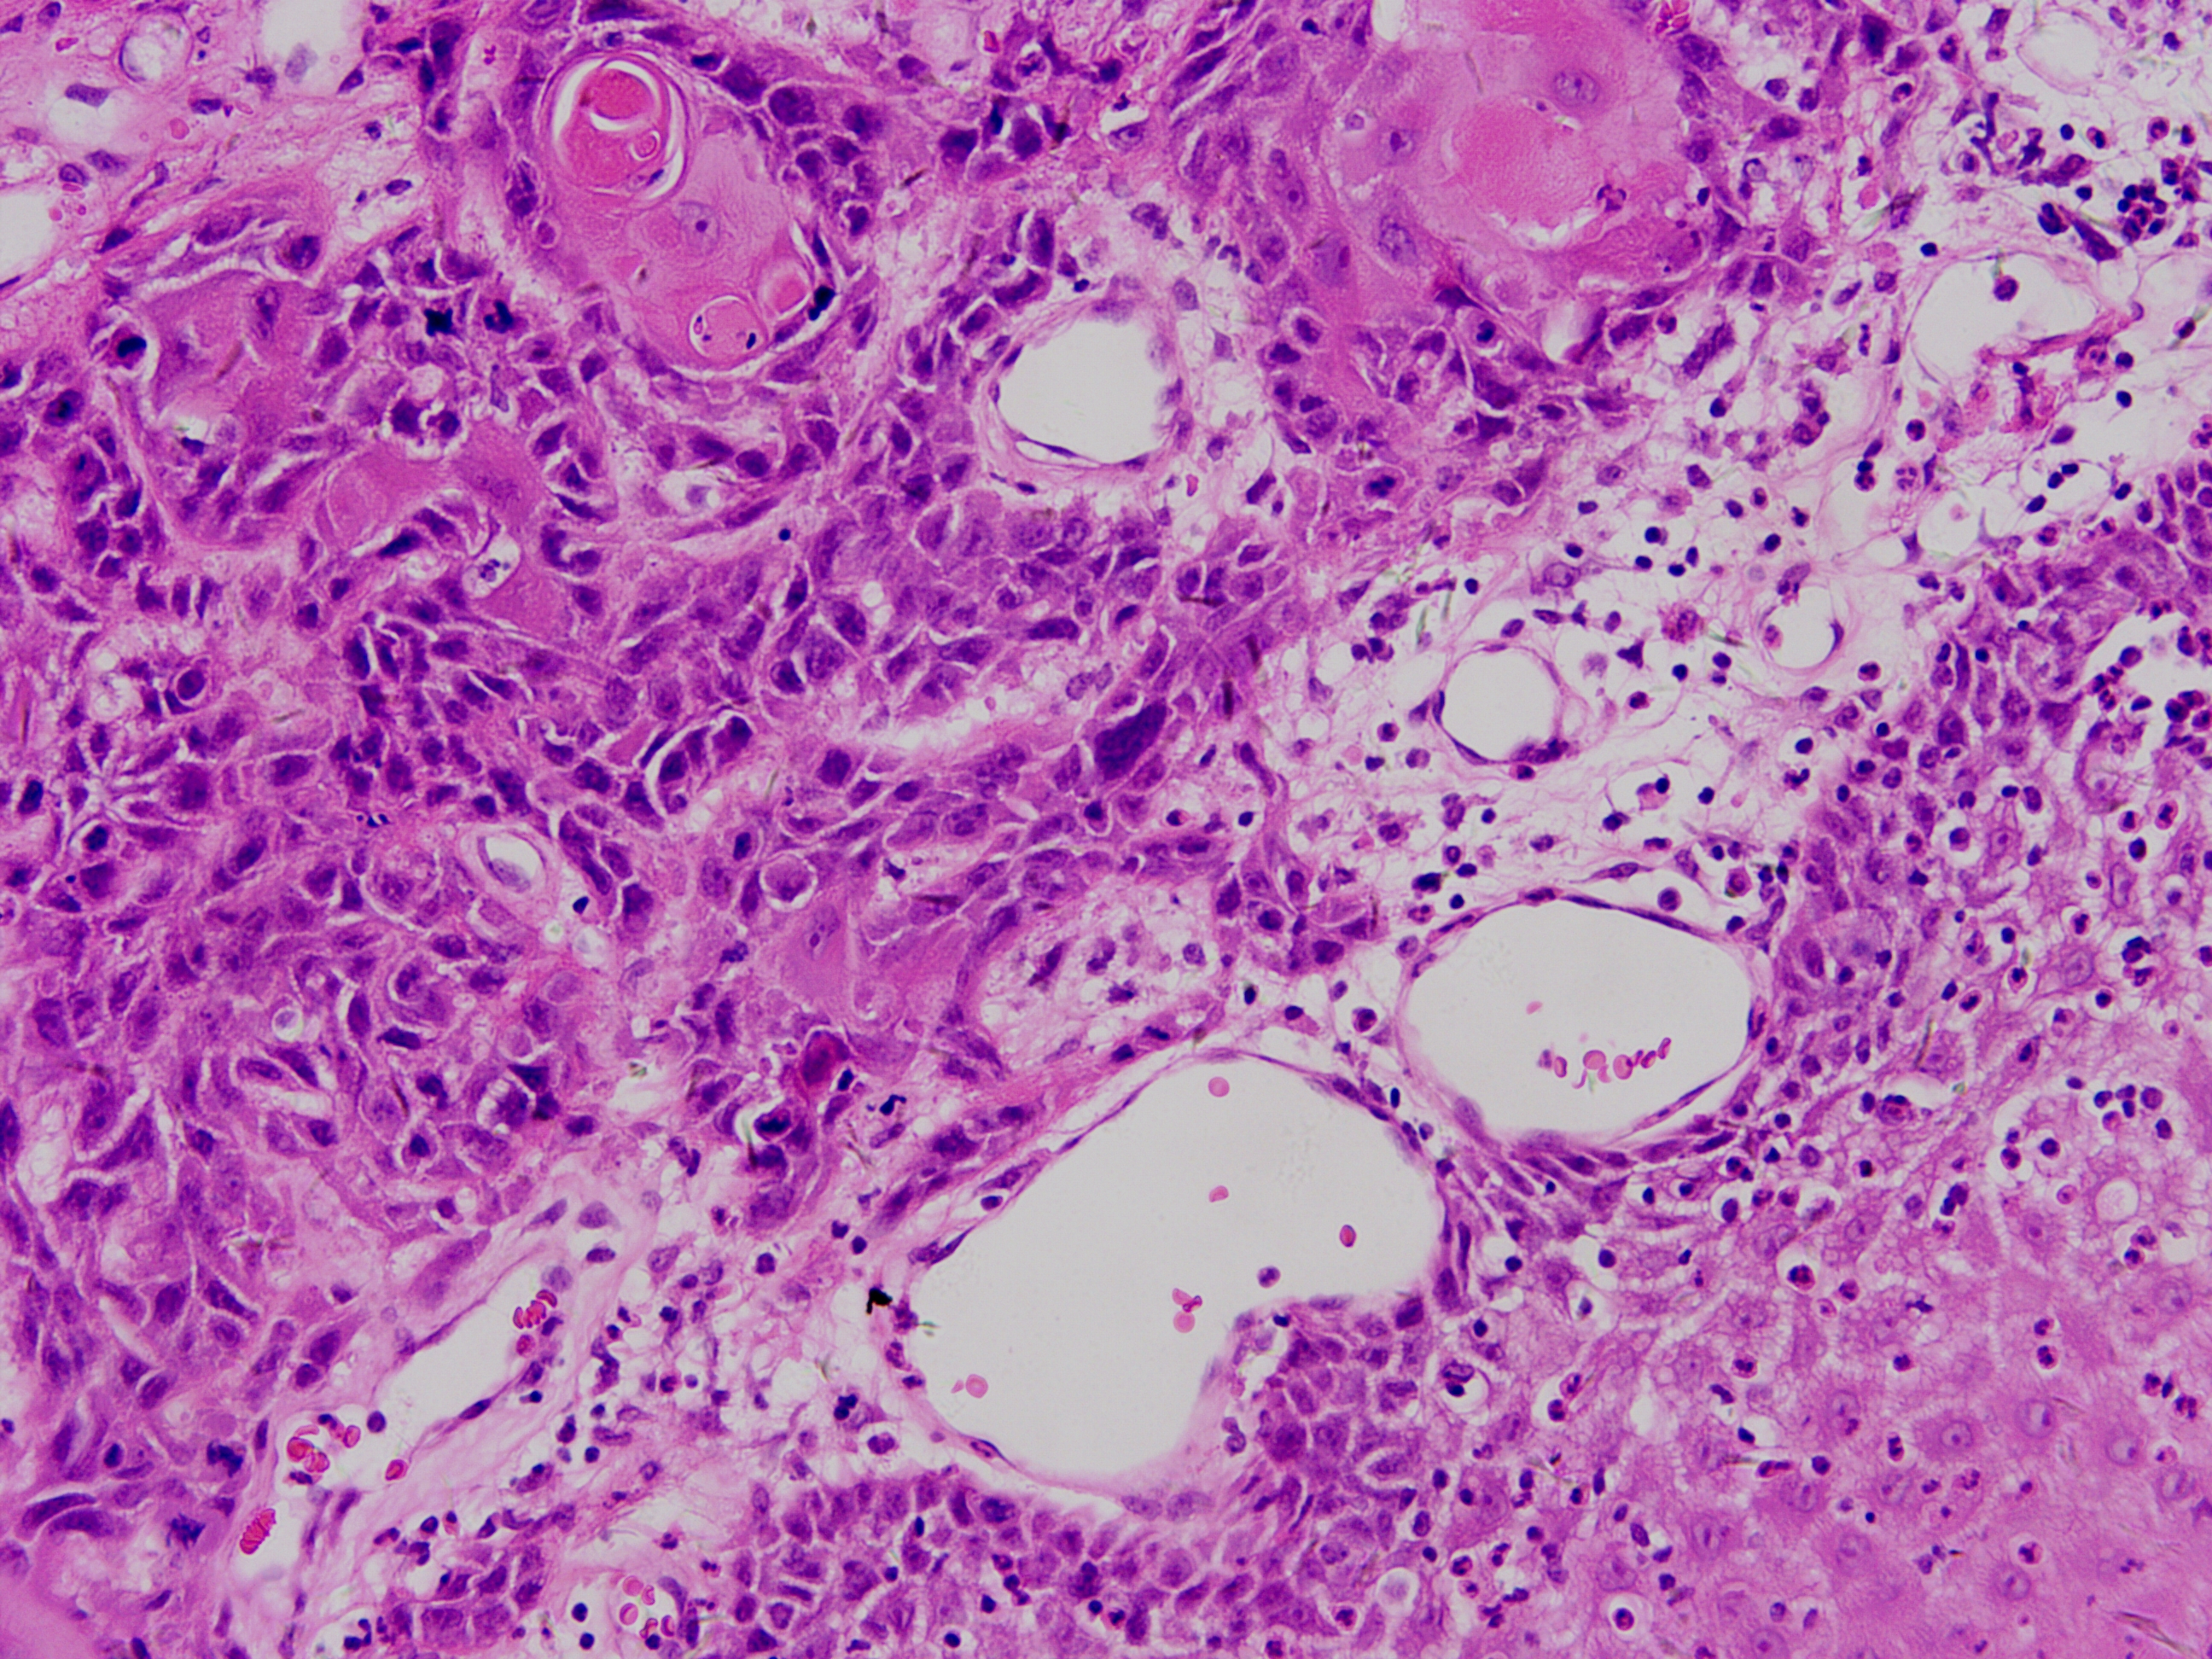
(H&E, original magnification x200)
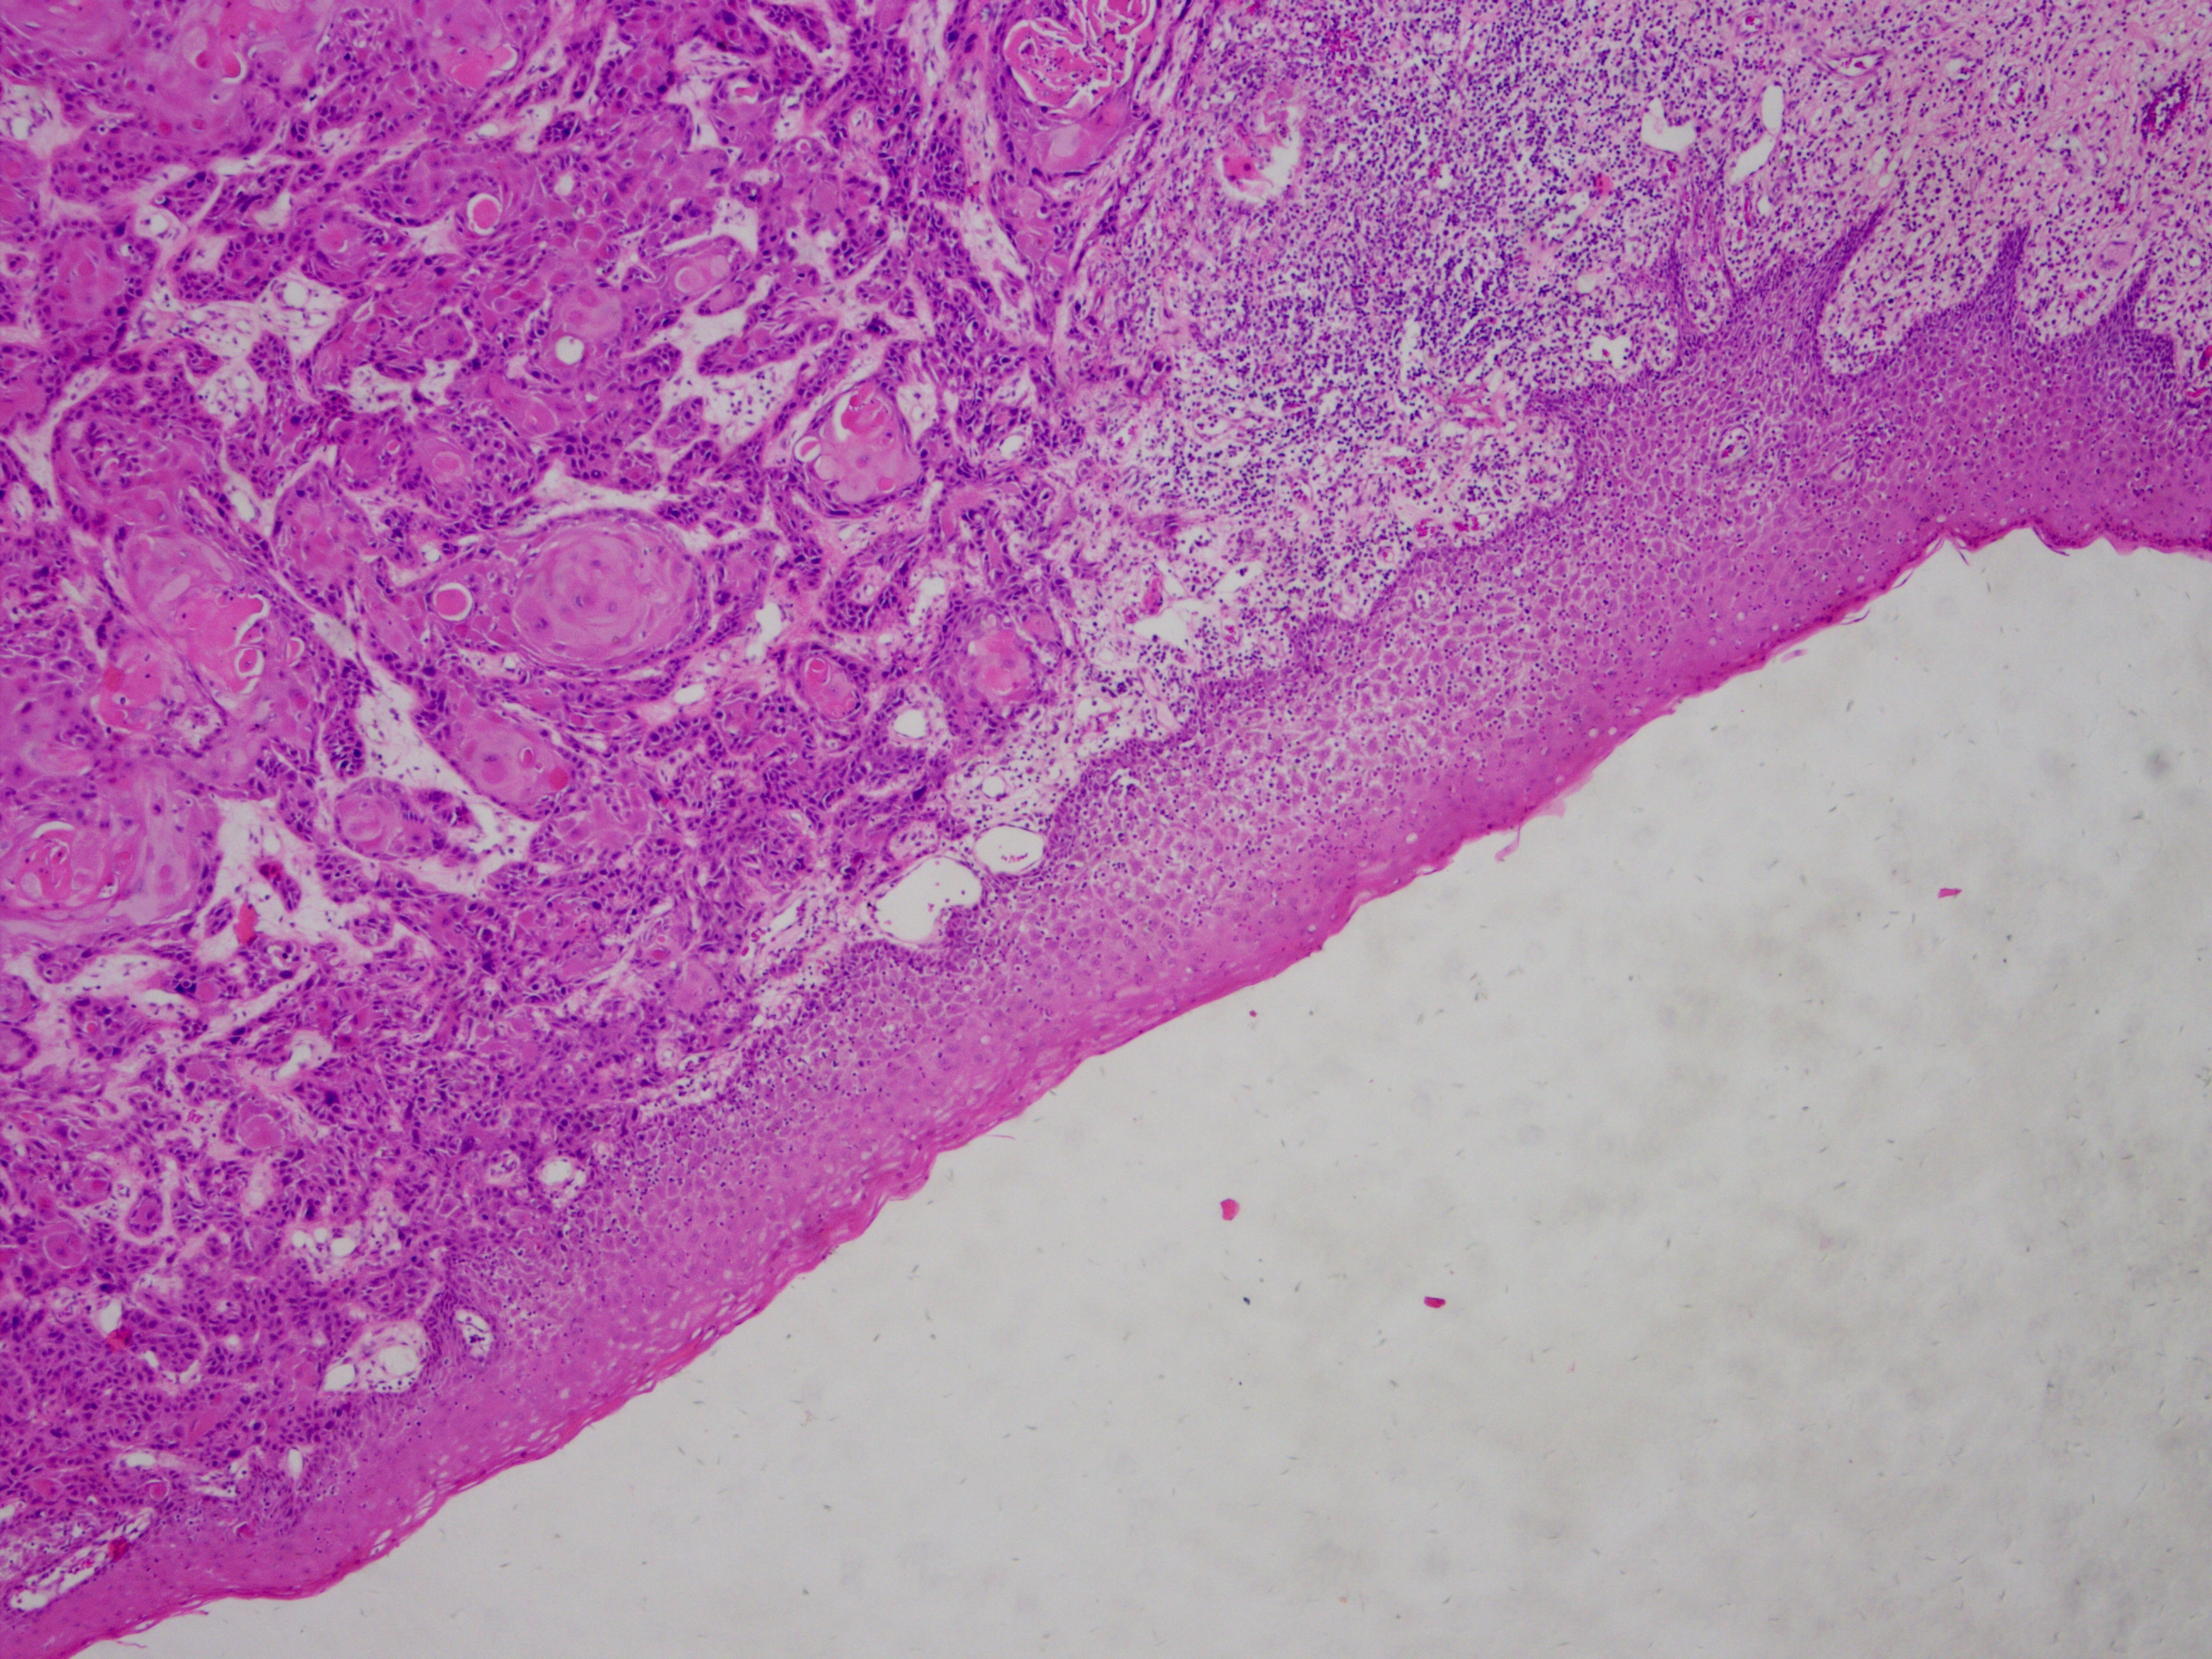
(H&E, original magnification x40)
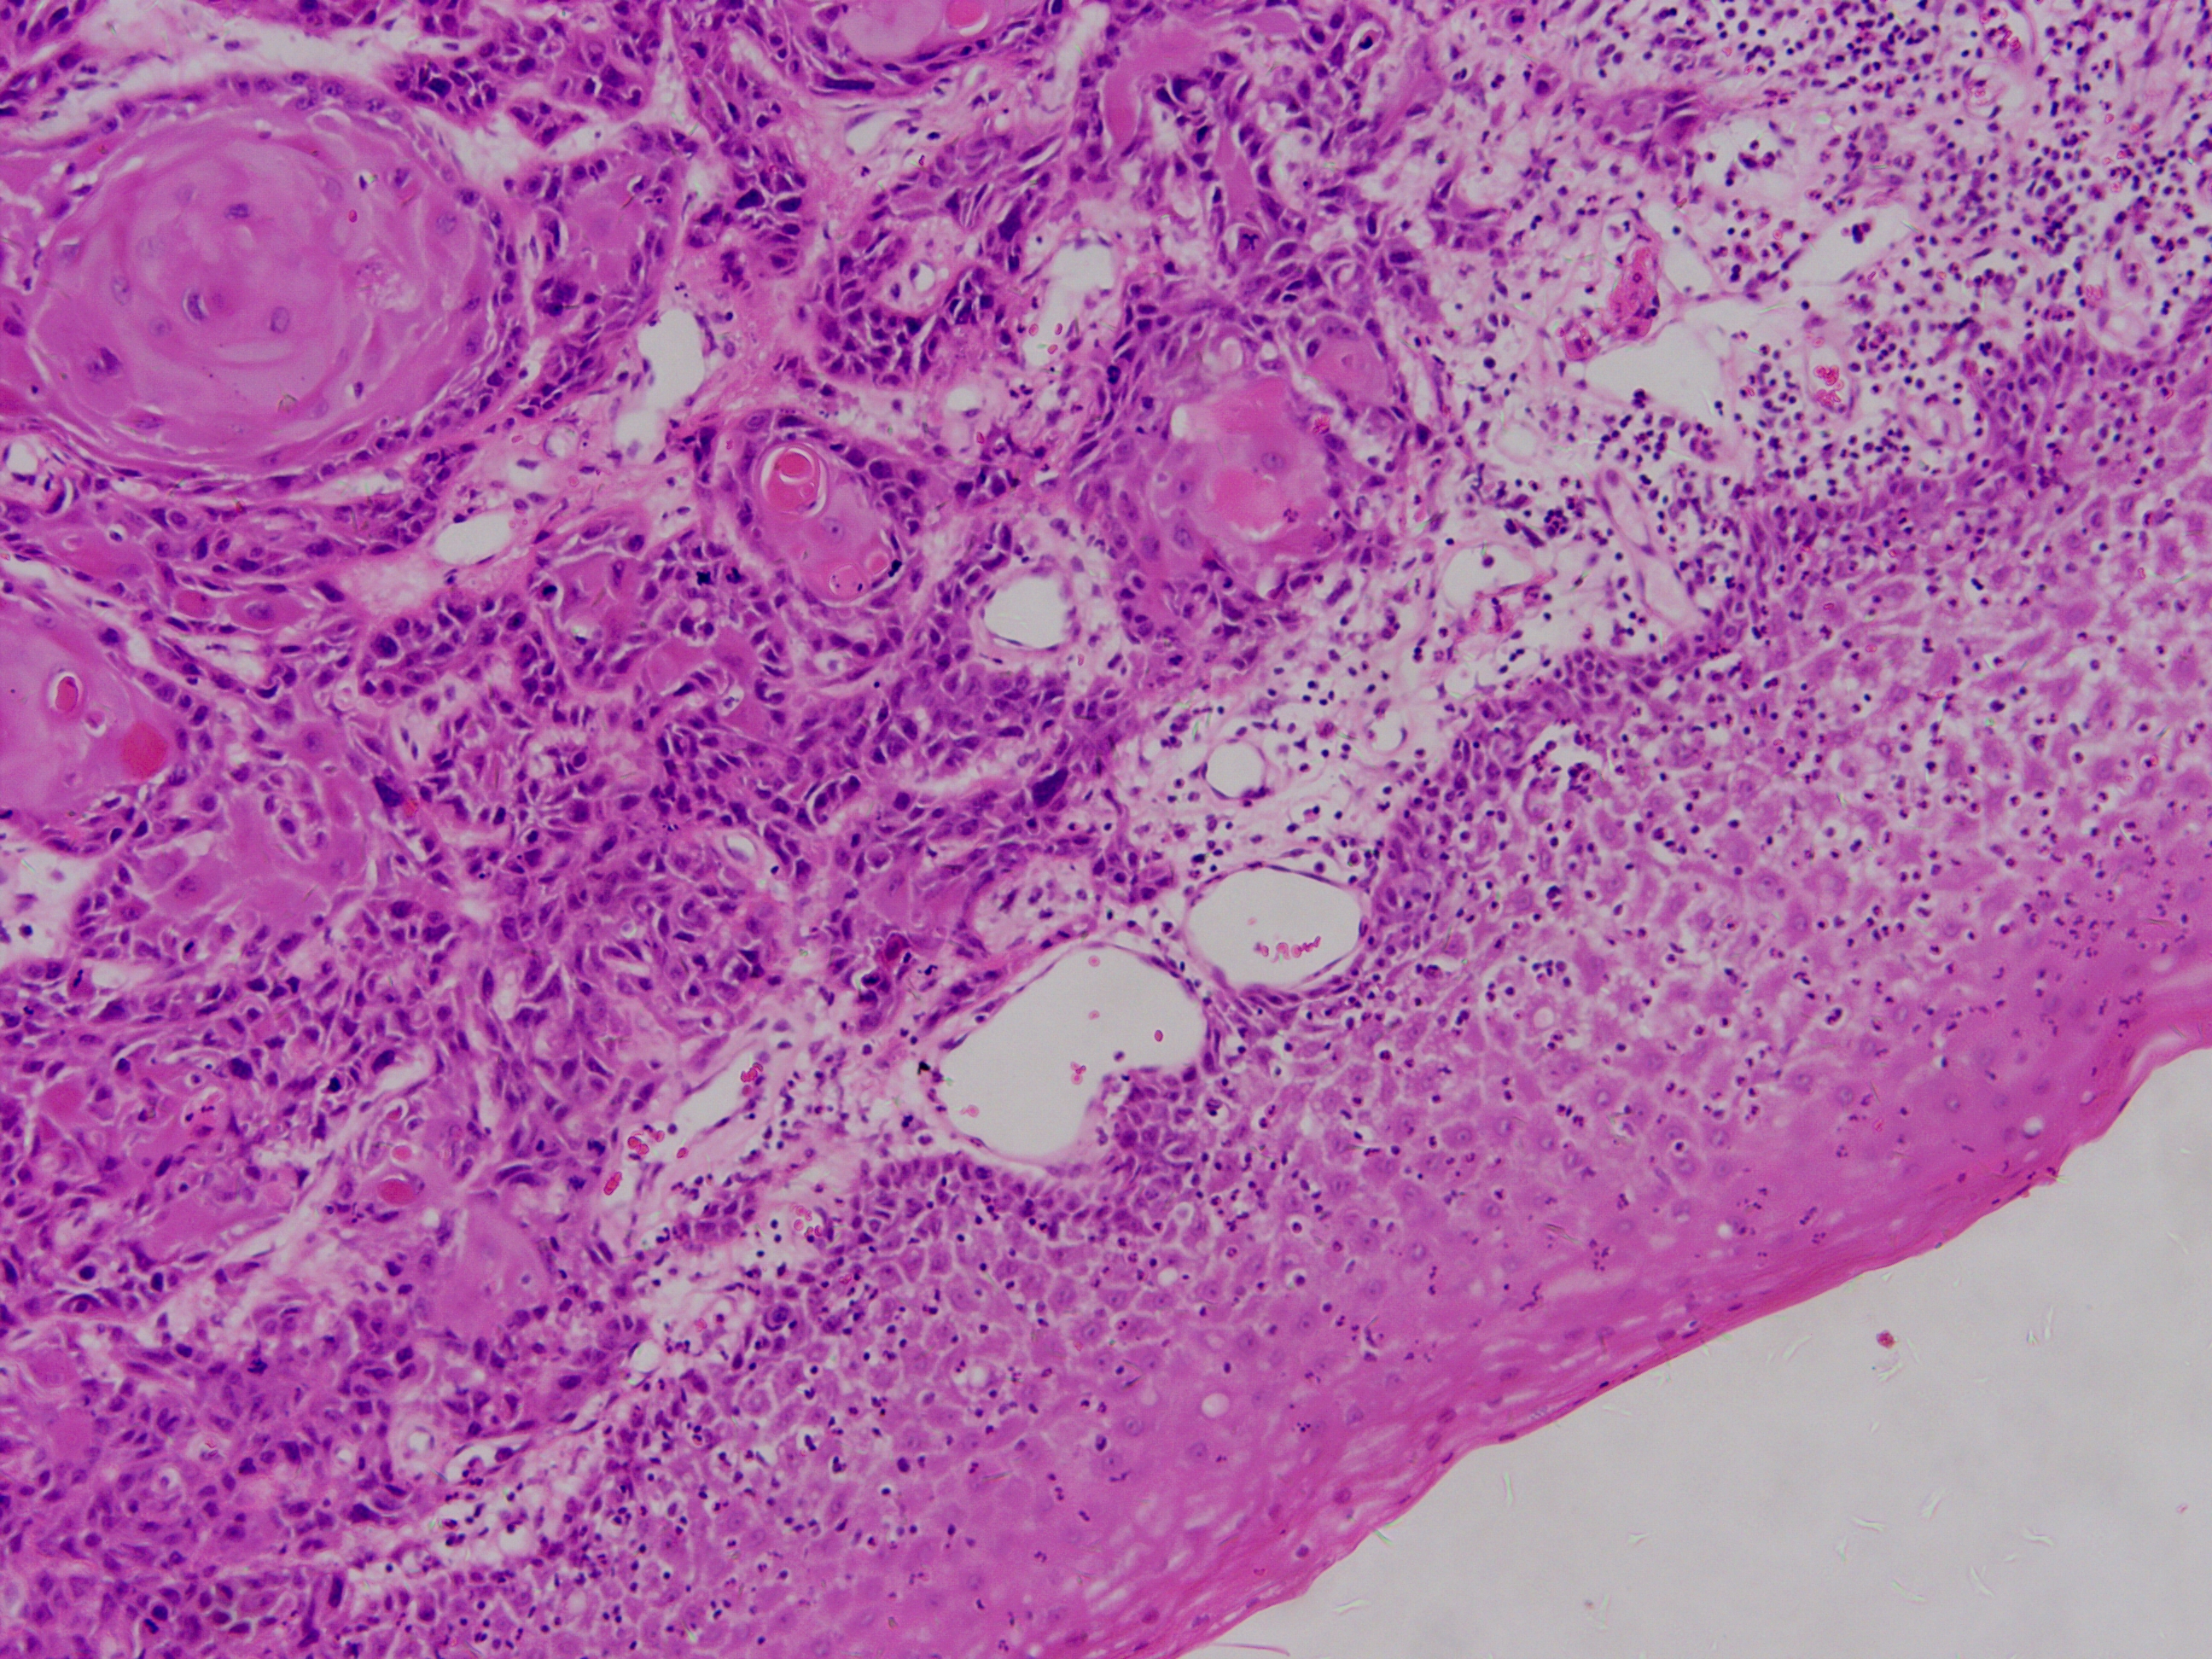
(H&E, original magnification x100)
H&E section from the tongue showing the lesion.
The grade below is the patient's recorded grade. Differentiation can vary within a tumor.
Diagnosis: oral squamous cell carcinoma
Histologic grade: well differentiated